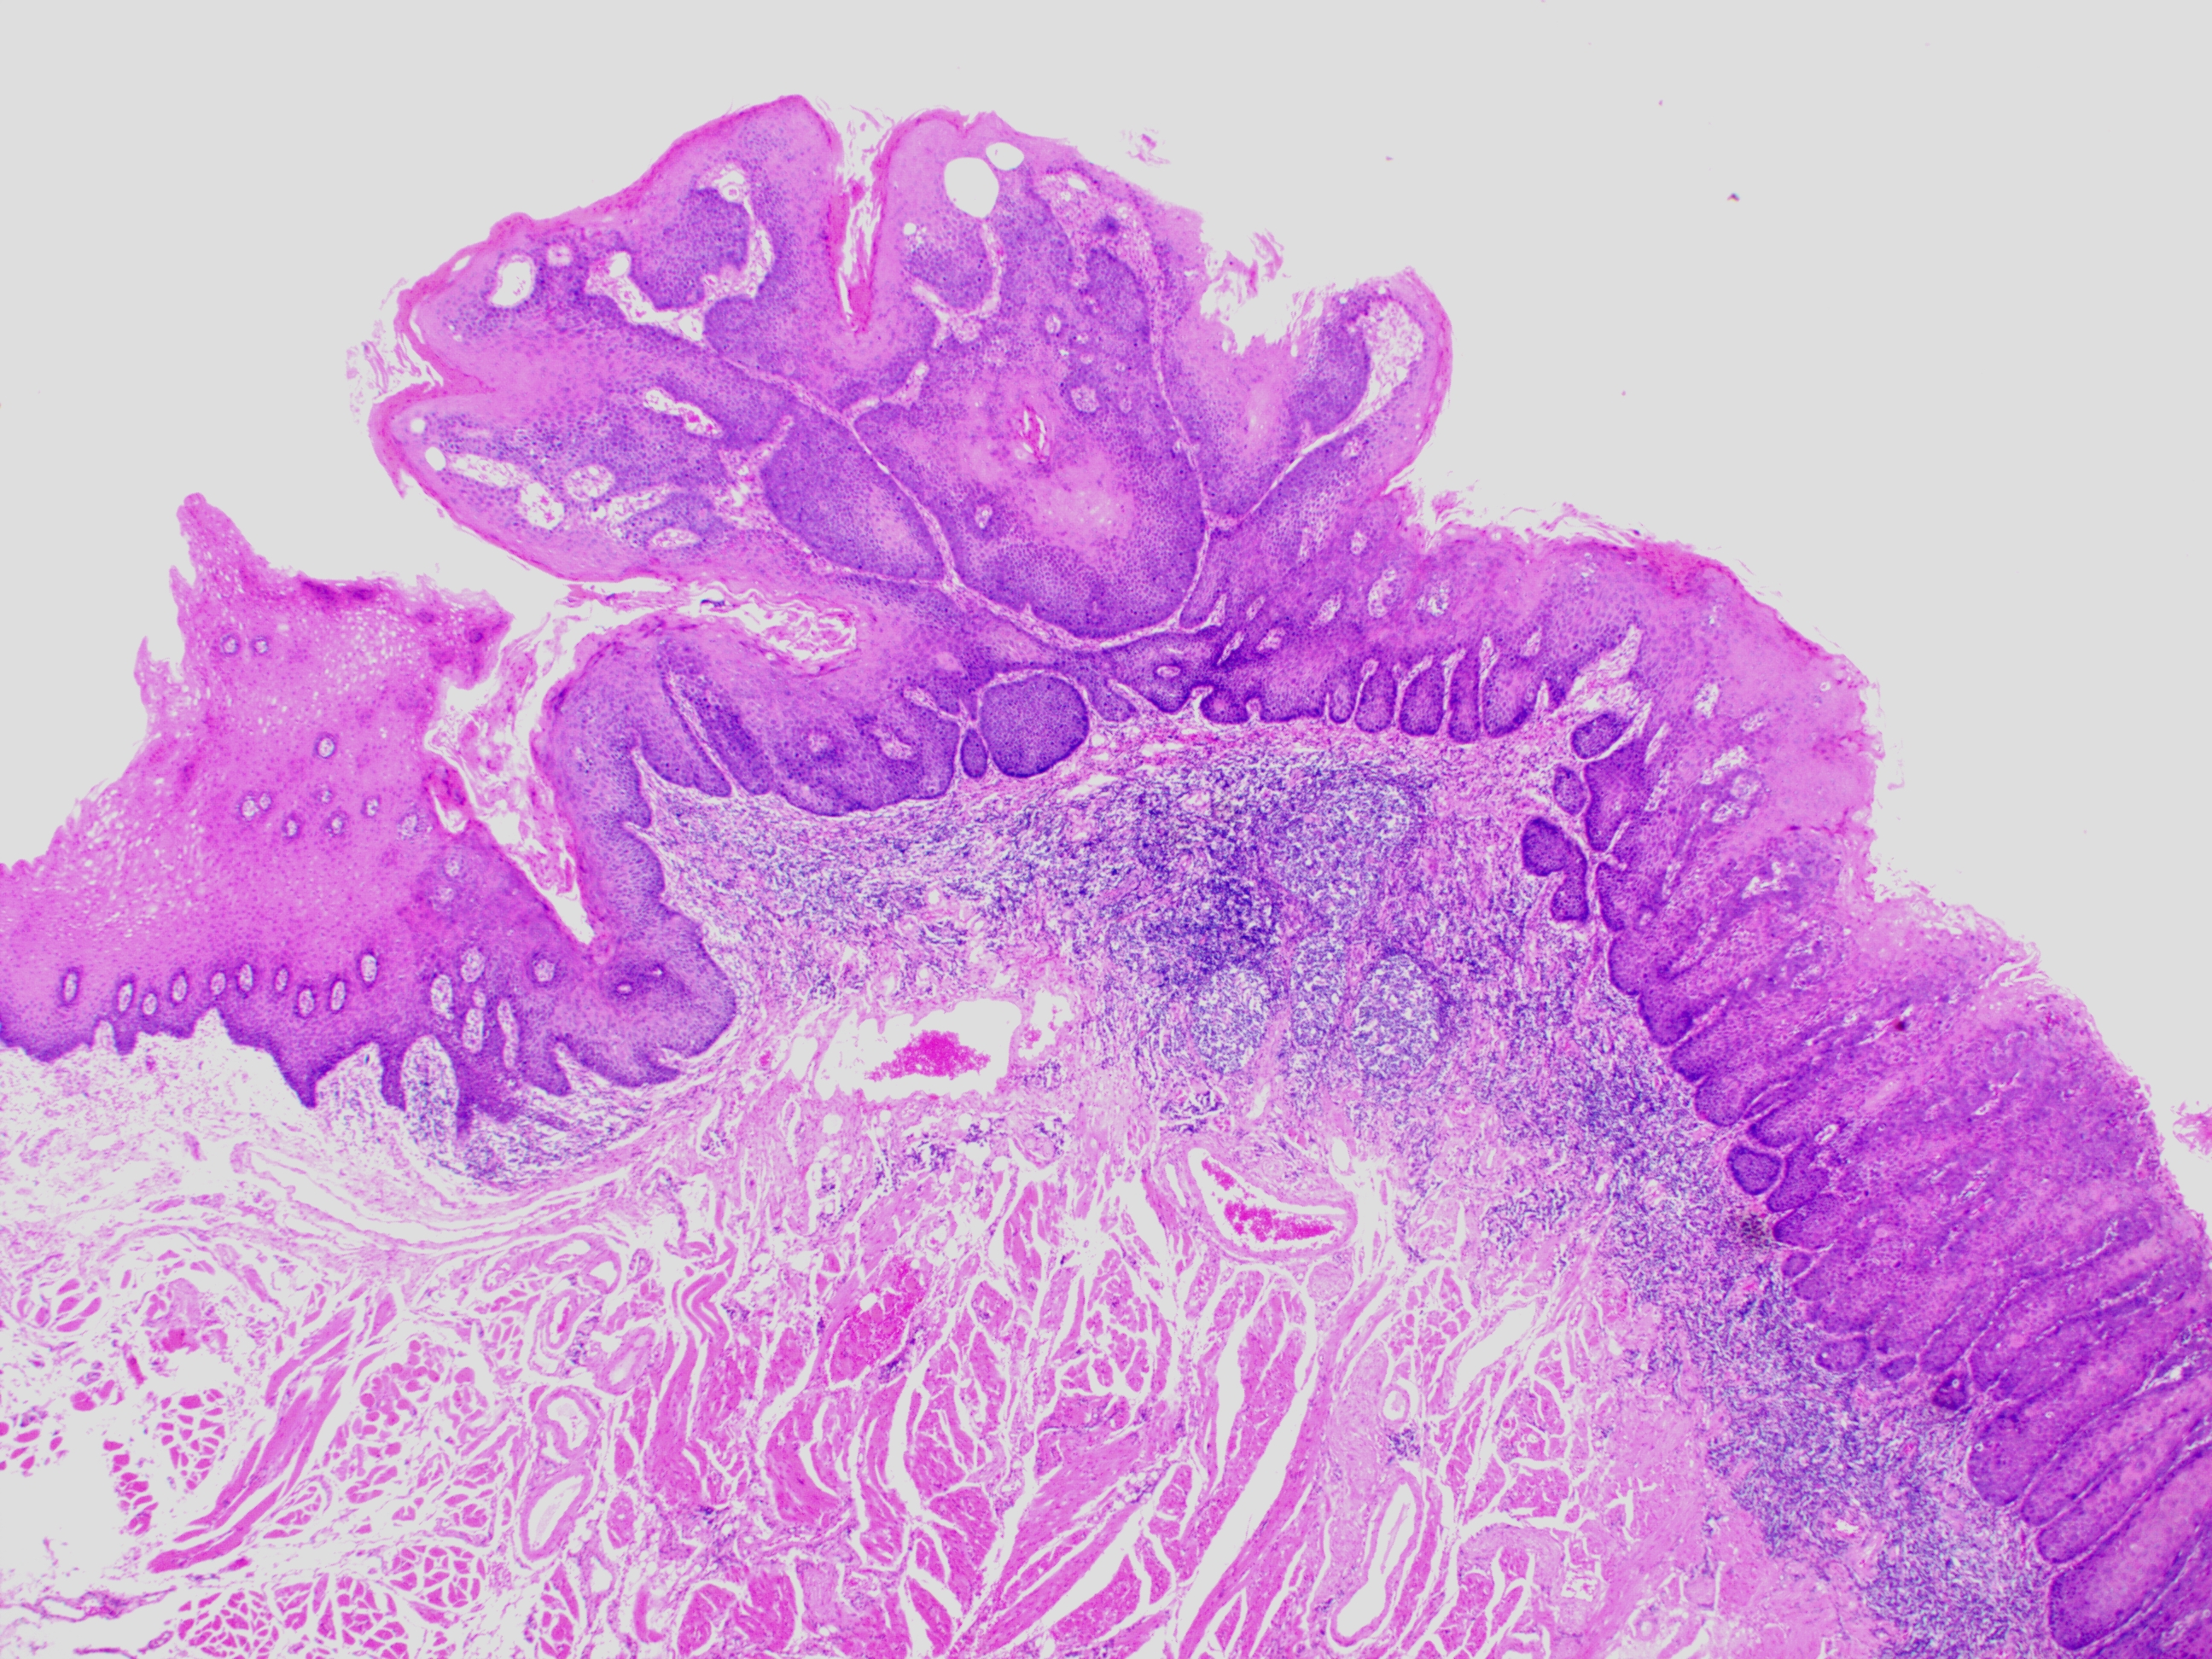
View 1: ×20.
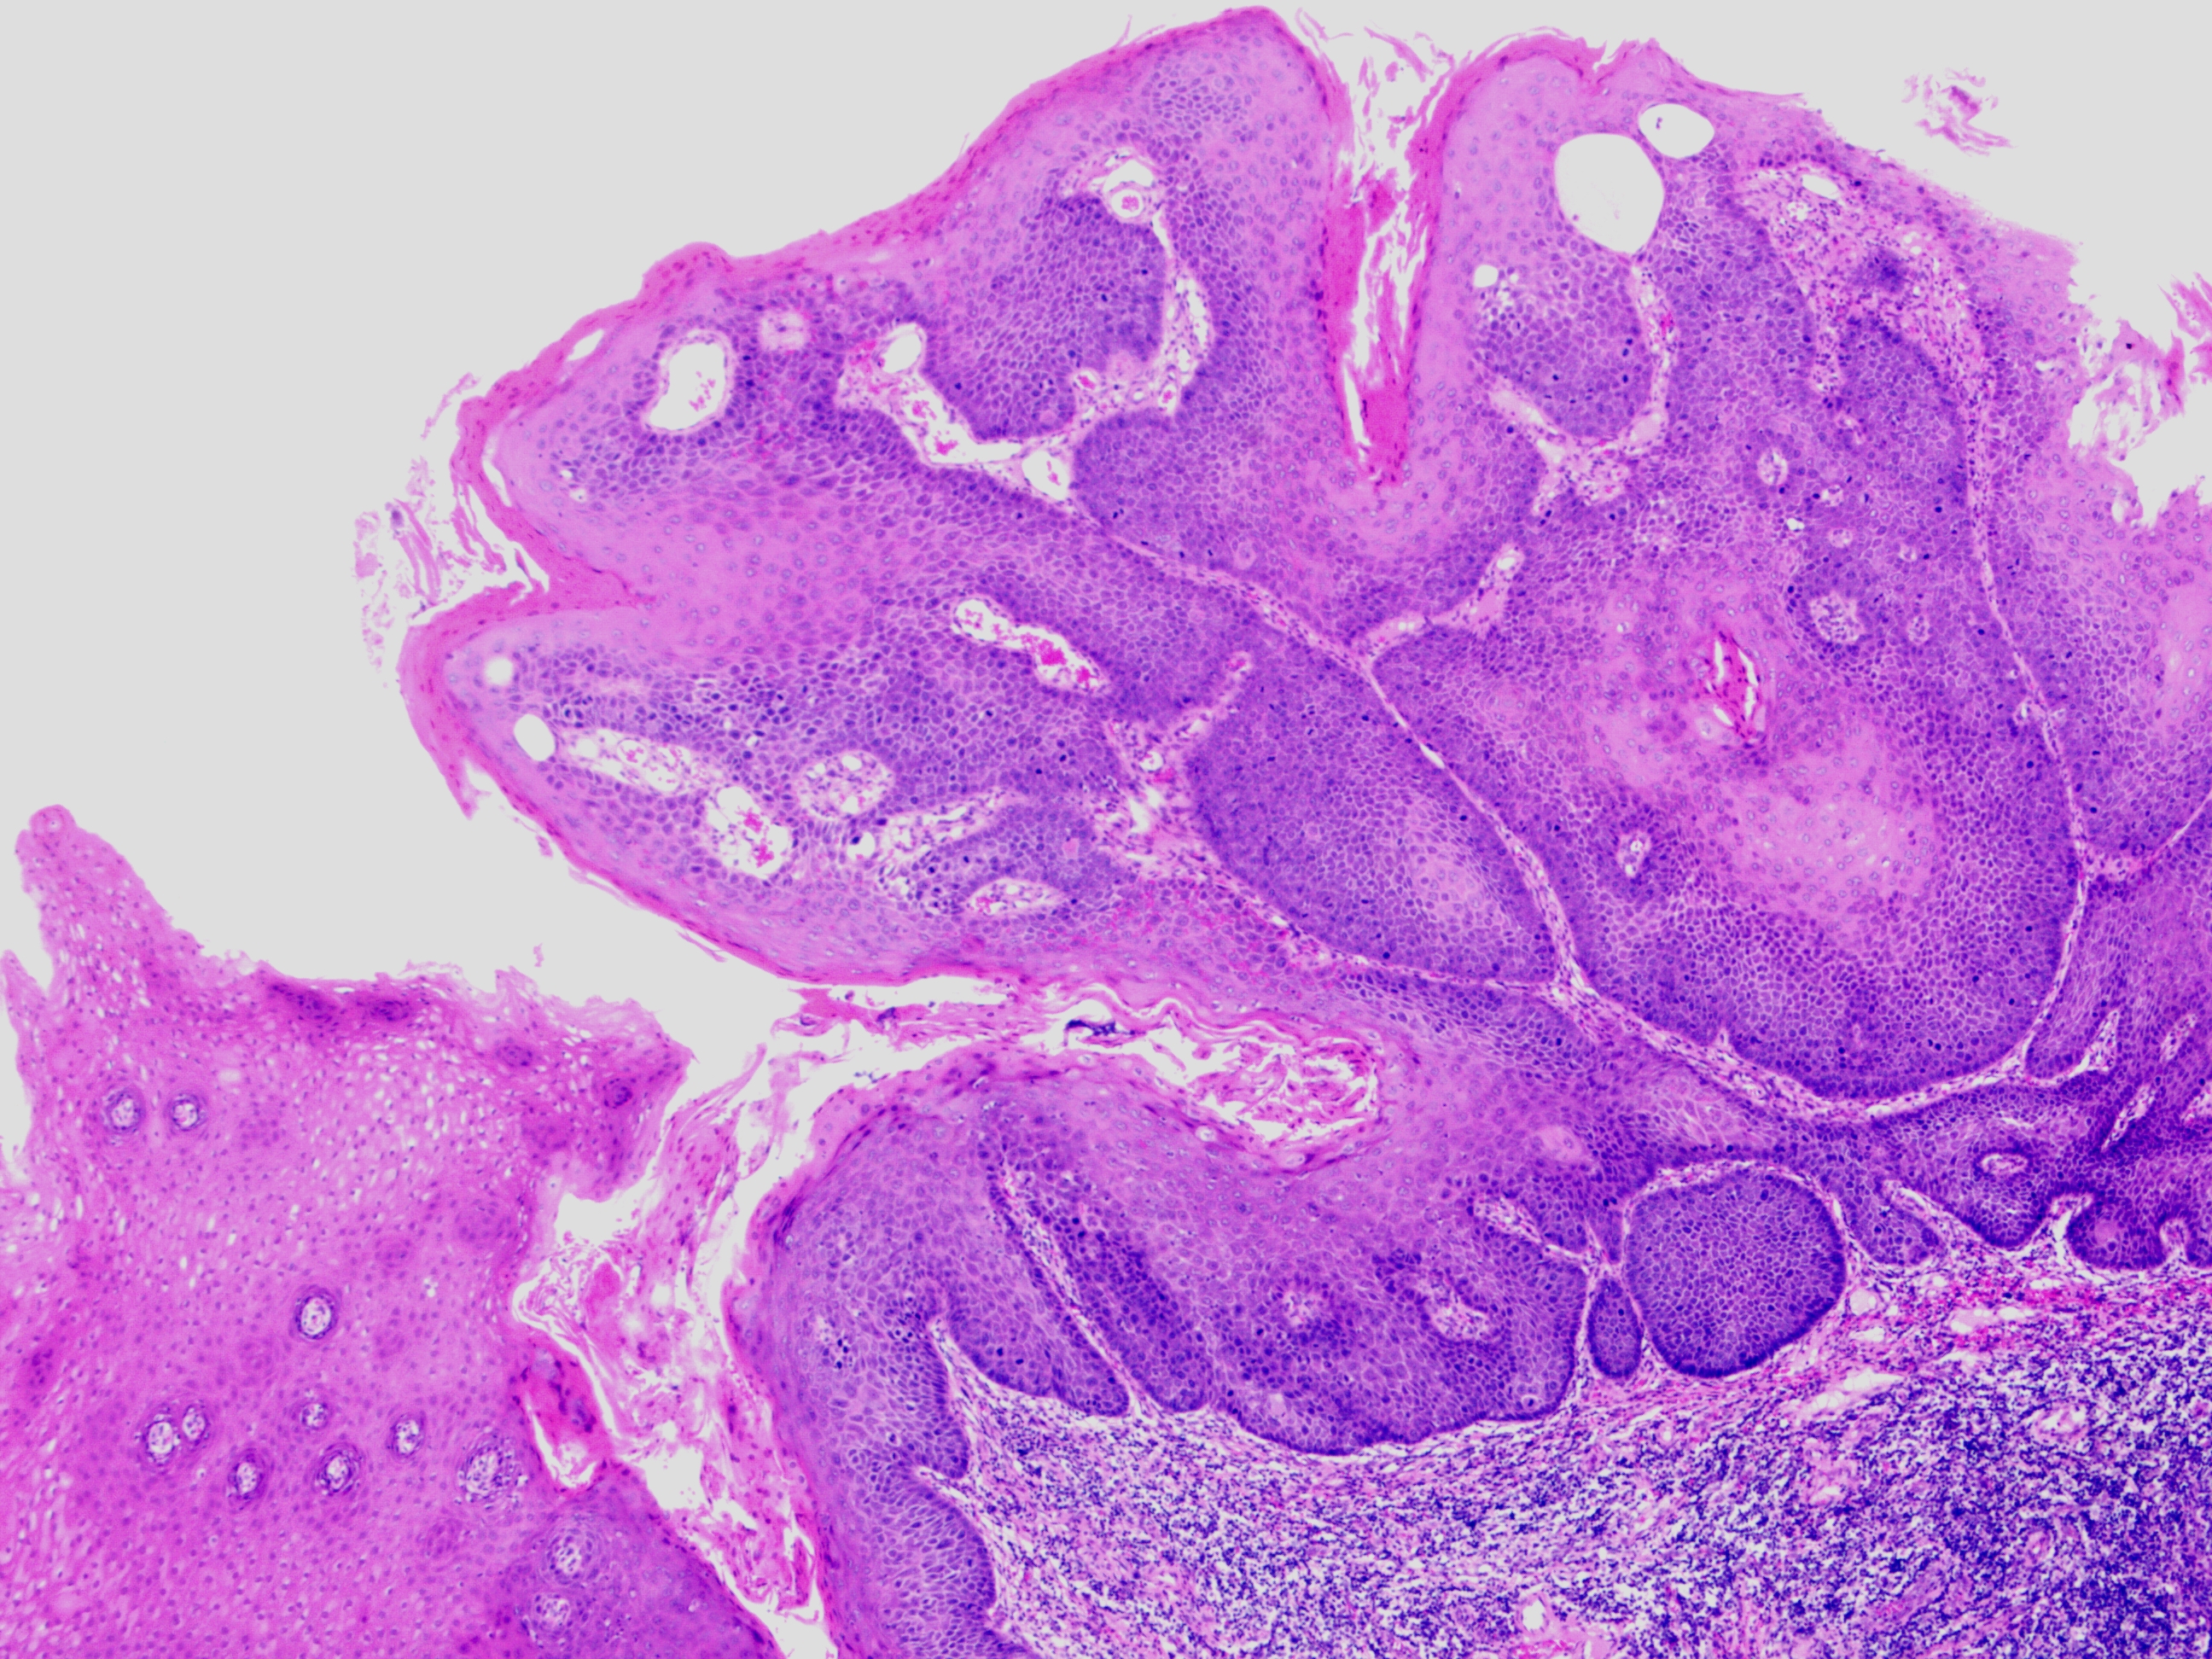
View 2: ×40.
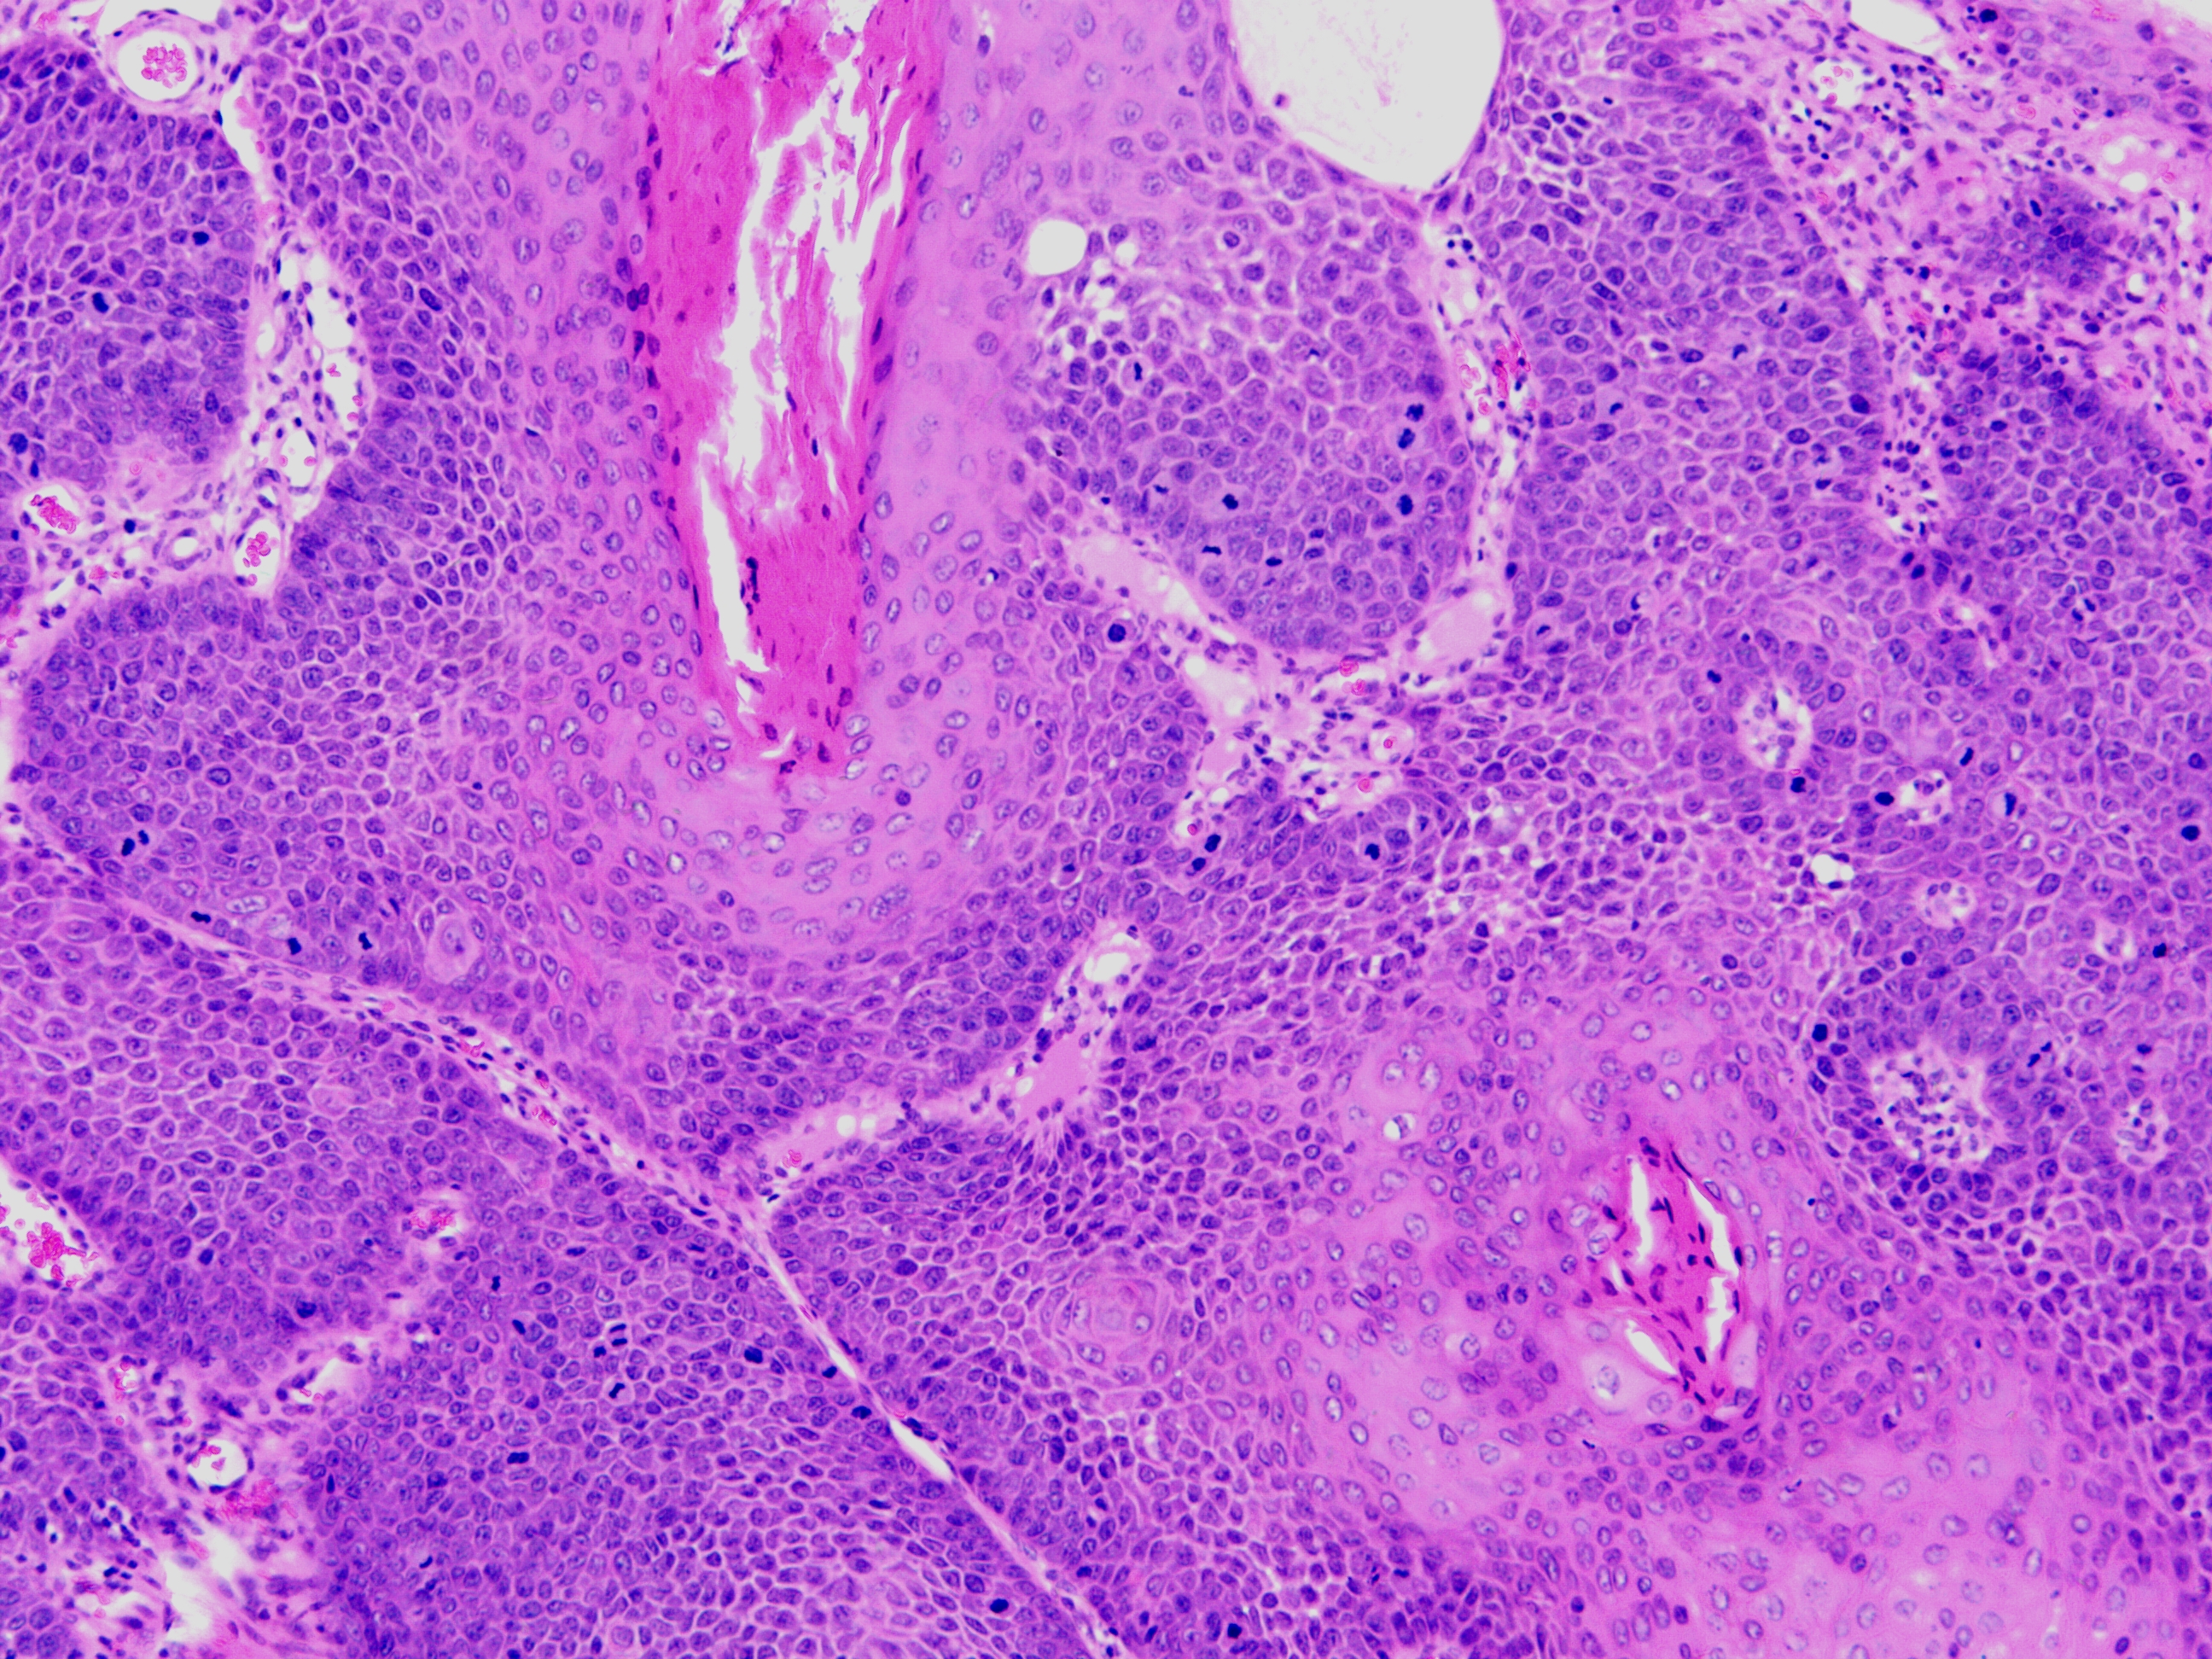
View 3: ×100.
Hematoxylin and eosin section from the tongue, with the lesion photographed through the microscope.
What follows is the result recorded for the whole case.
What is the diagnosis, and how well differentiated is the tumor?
Squamous cell carcinoma, well differentiated.